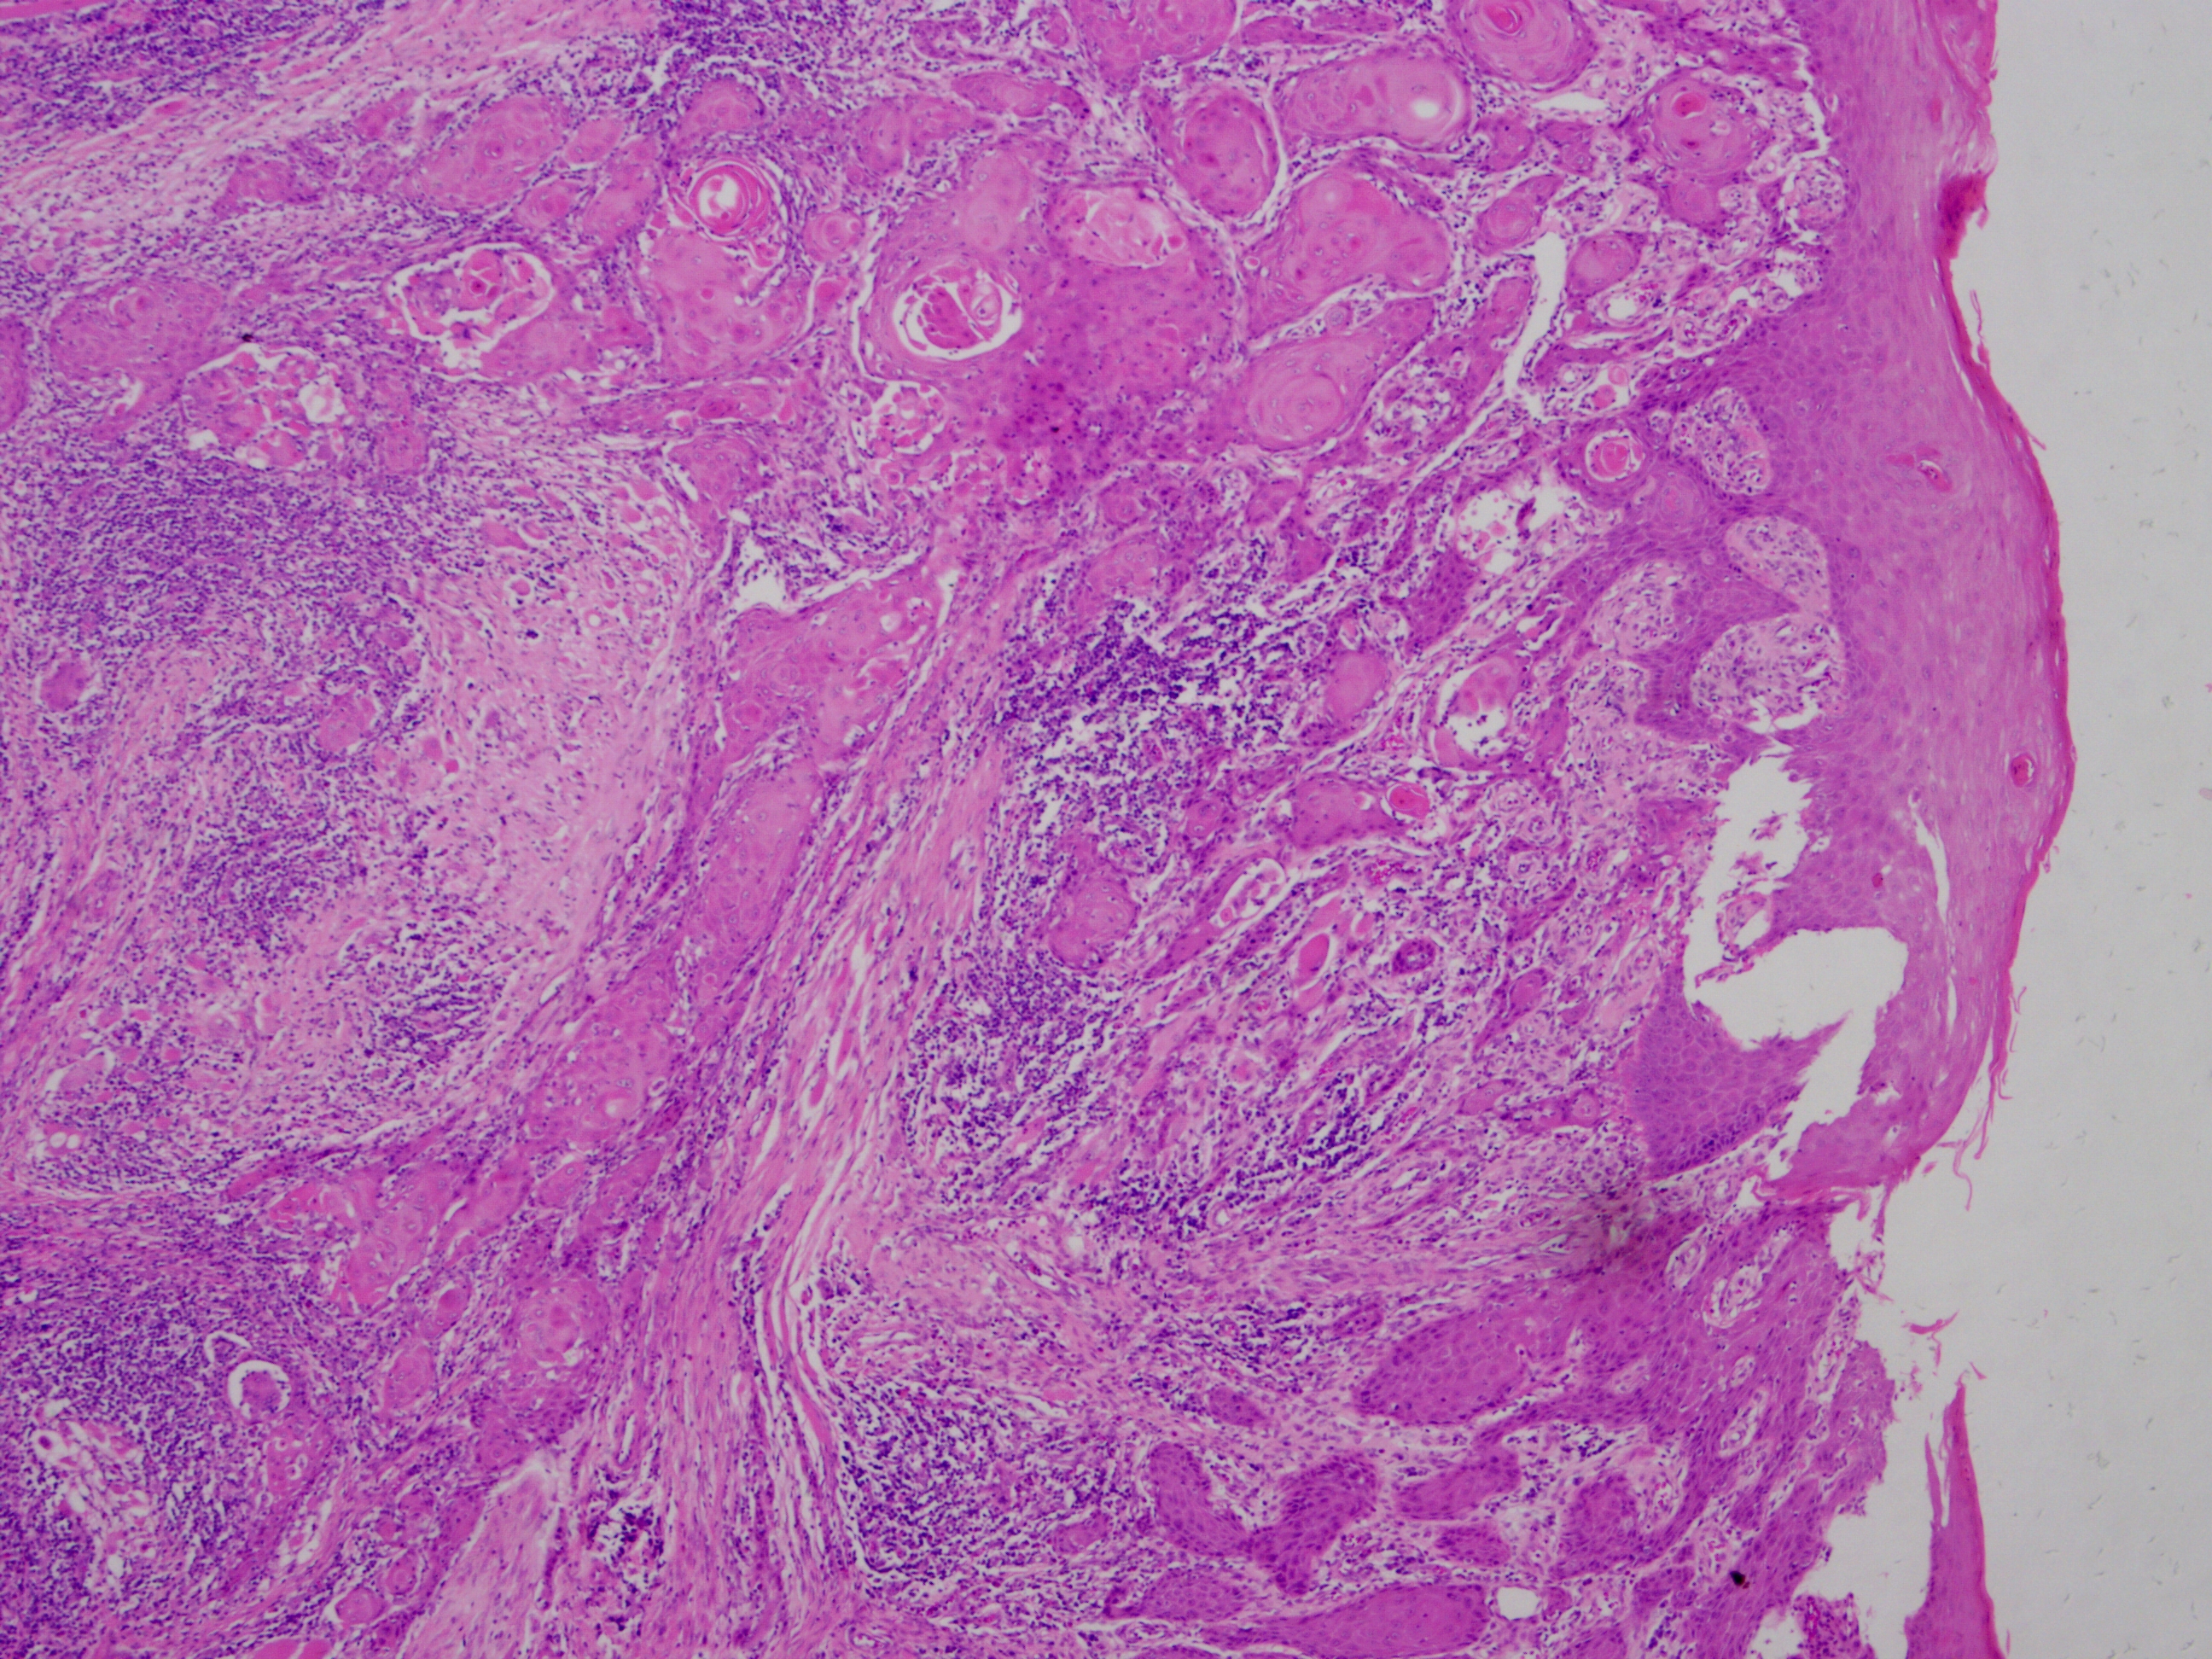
Figure 1. H&E, 4× objective.
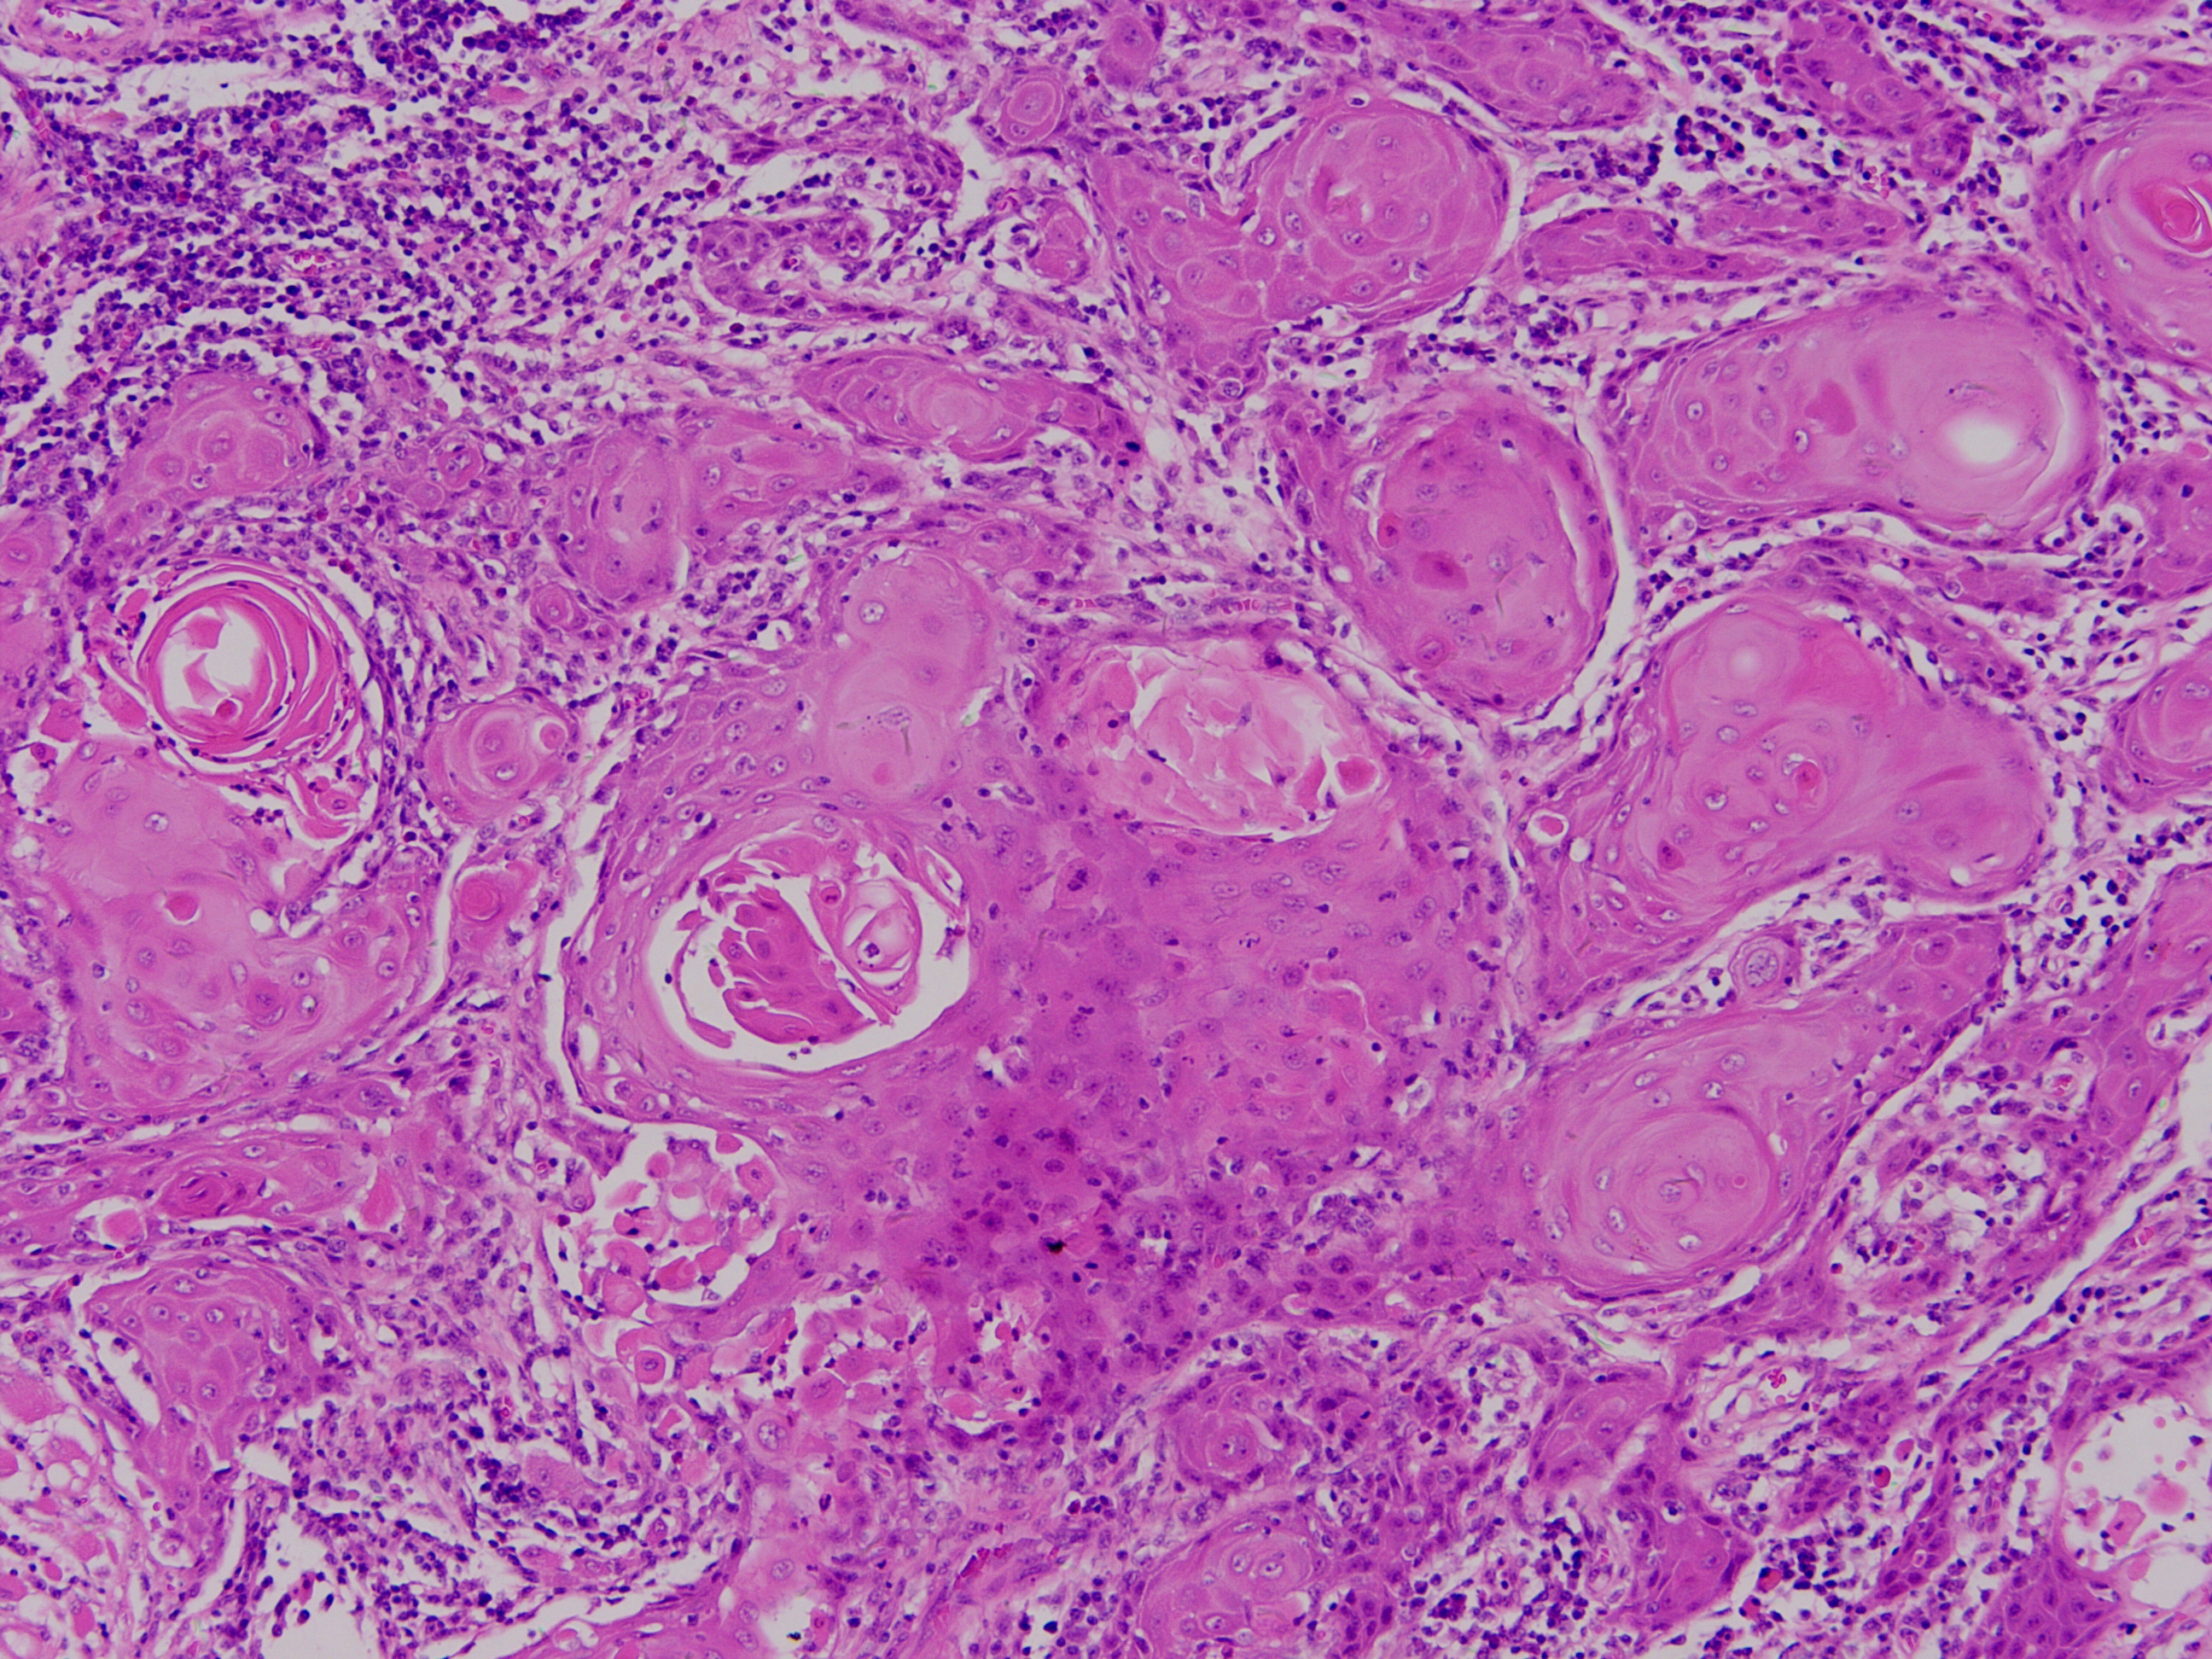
Figure 2. H&E, 10× objective.
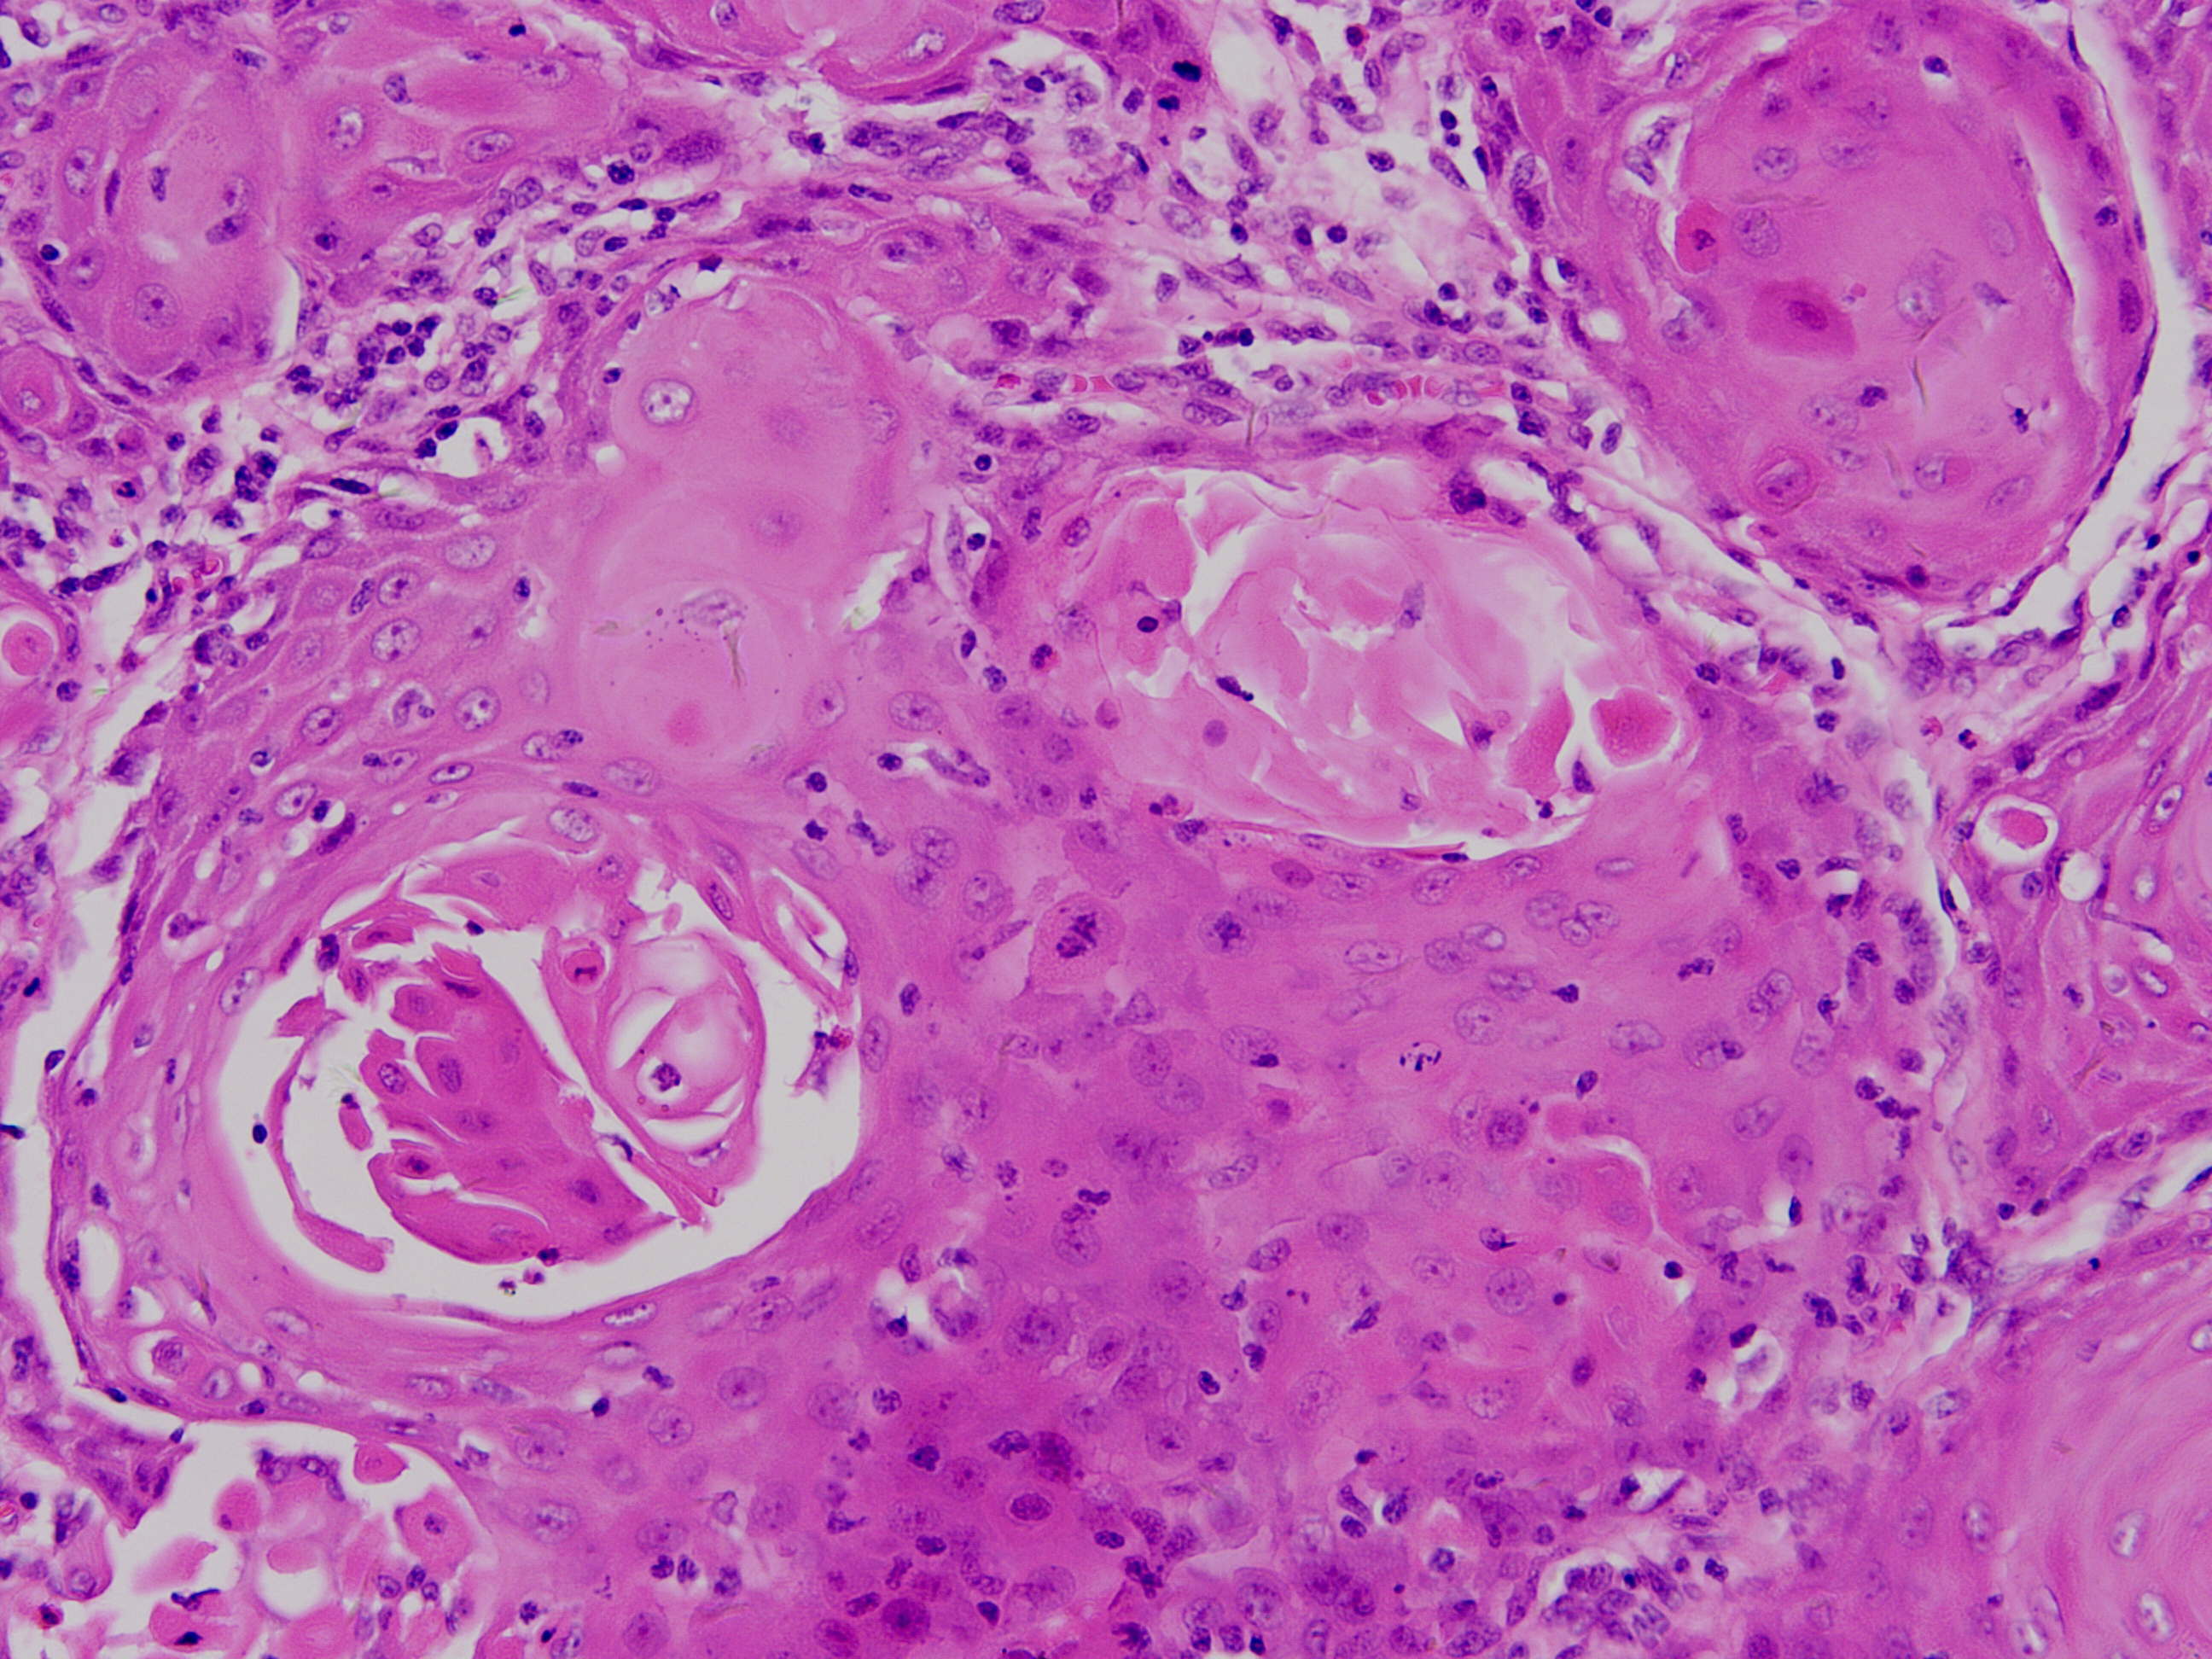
Figure 3. H&E, 20× objective.
Paraffin section from the tongue, H&E: three microscope photos from the lesion.
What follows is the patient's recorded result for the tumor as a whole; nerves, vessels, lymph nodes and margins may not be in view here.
Diagnosis: squamous cell carcinoma
Tumor differentiation: well differentiated
Intravascular tumor emboli: not recorded
Perineural invasion (PNI): not recorded
Regional lymph node metastasis: present
Surgical margin: clear of tumor